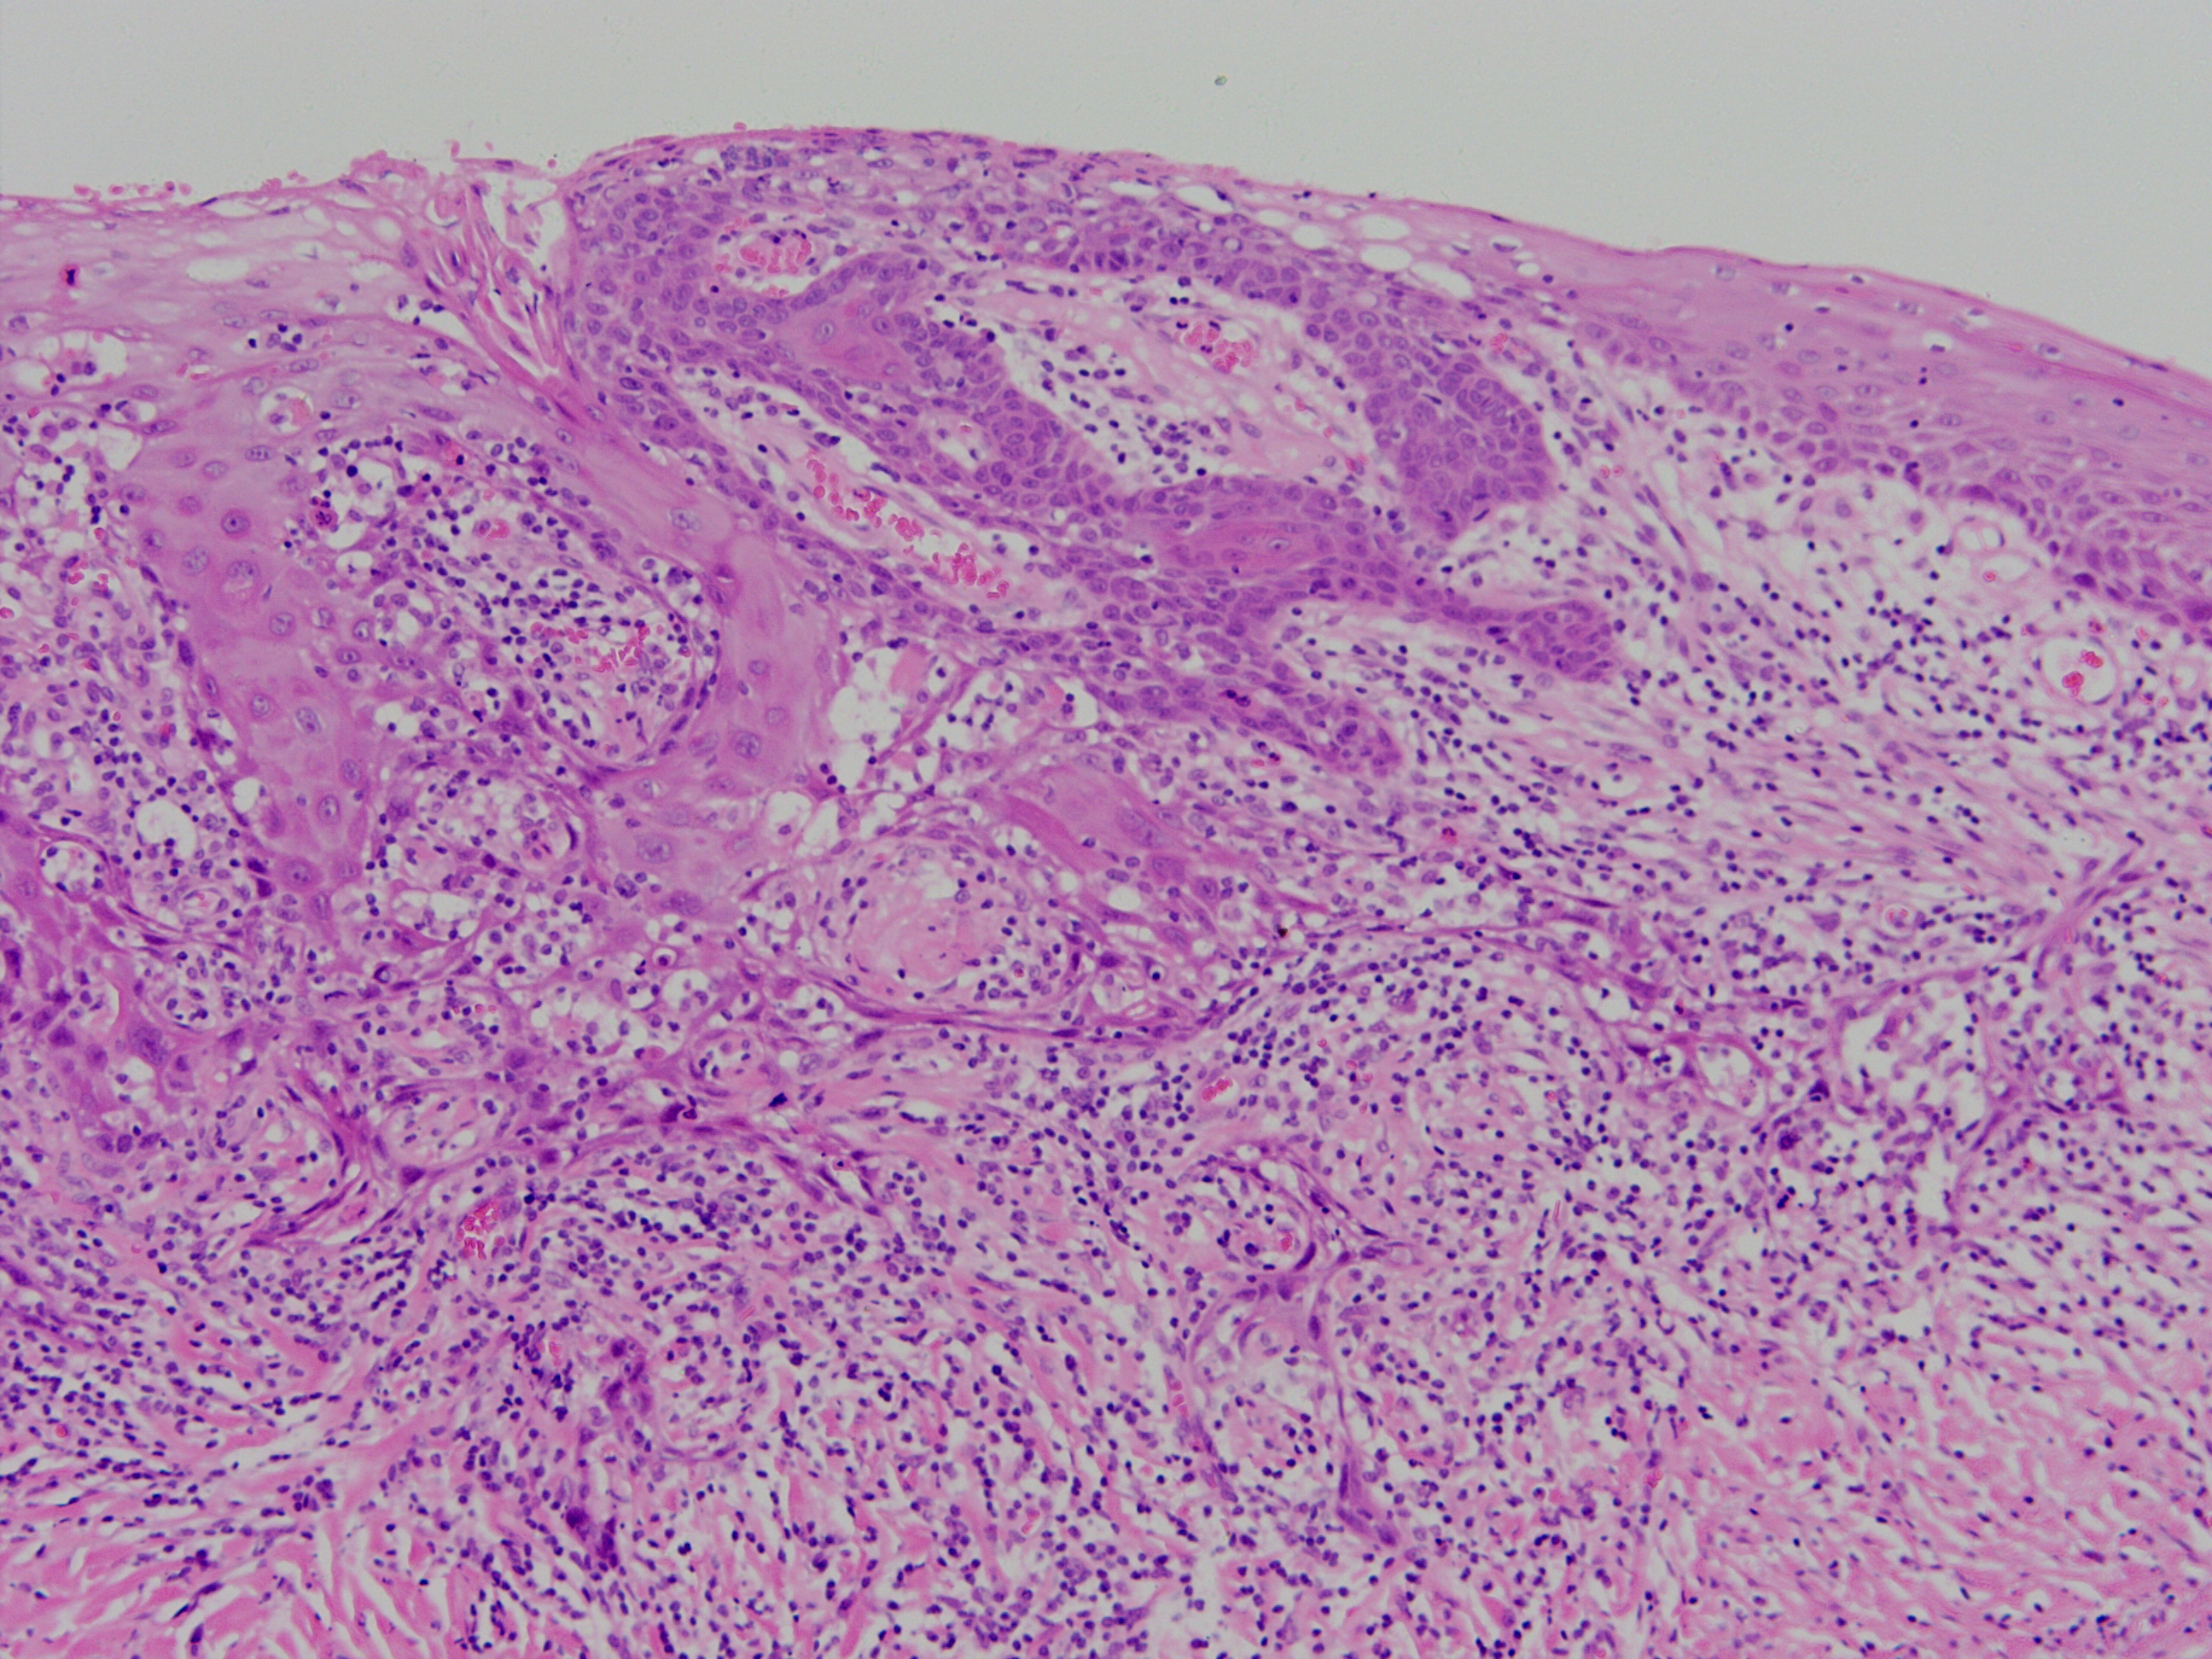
Above: original magnification x100.
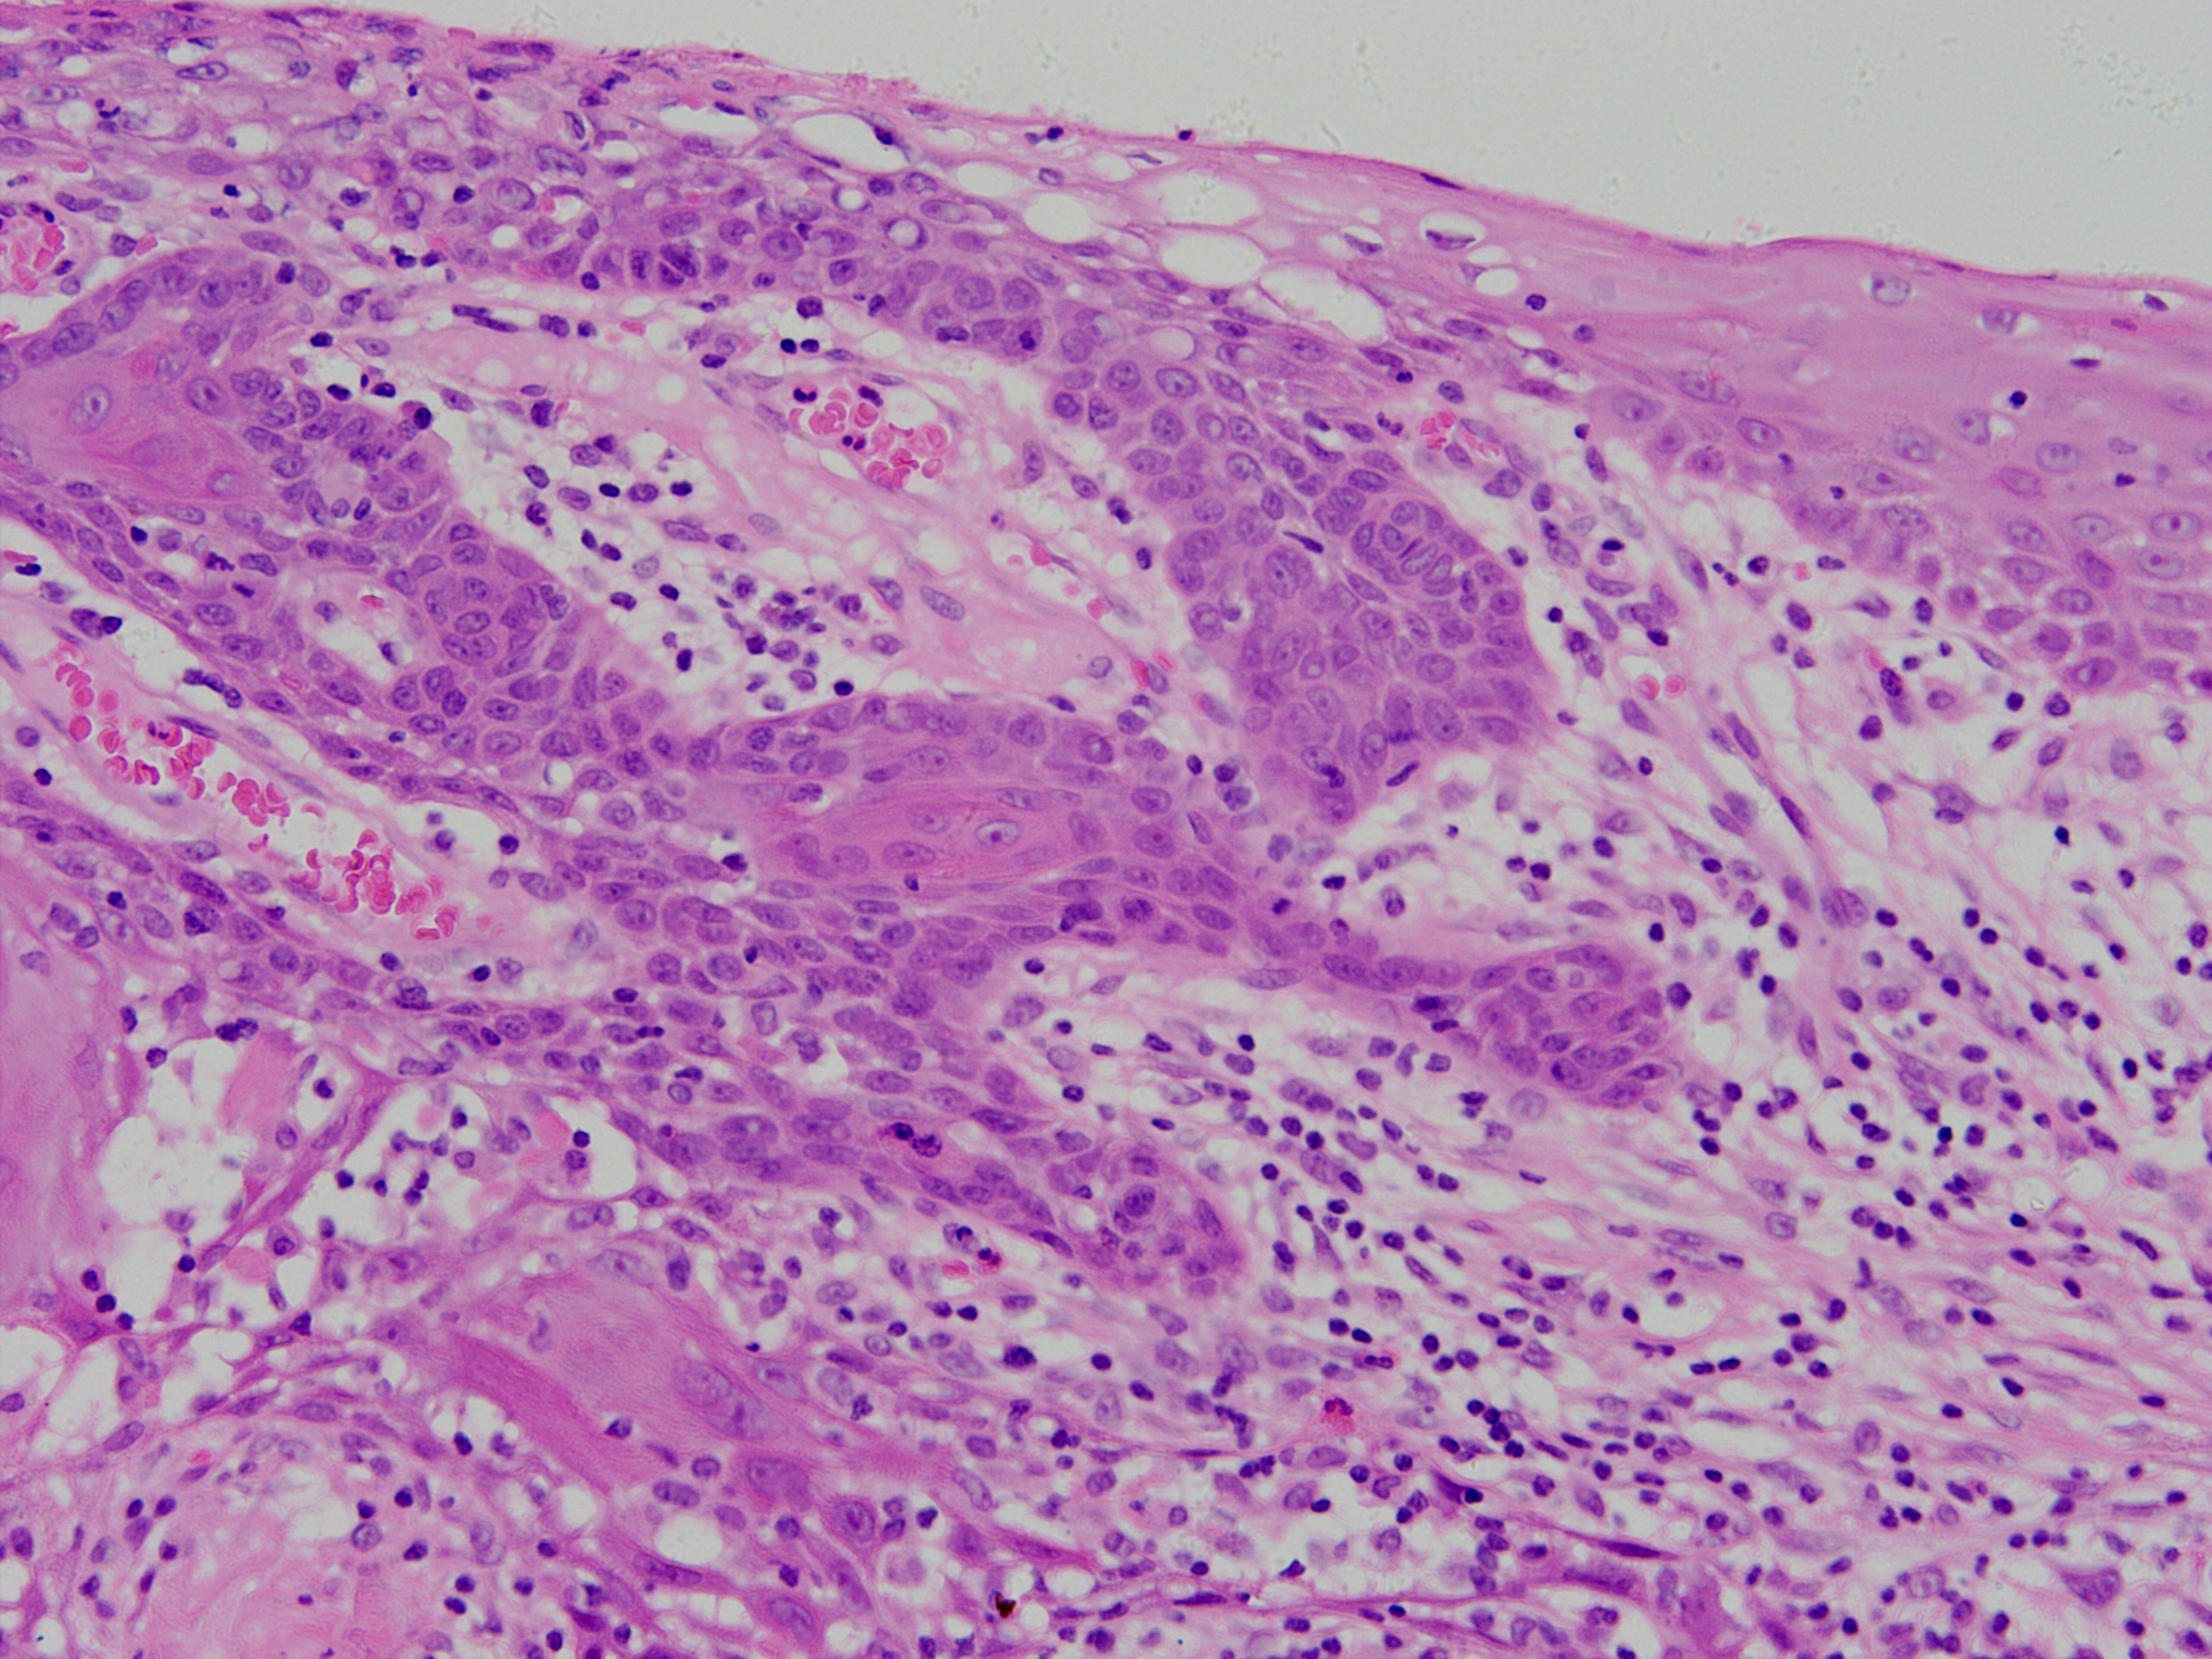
Above: original magnification x200.
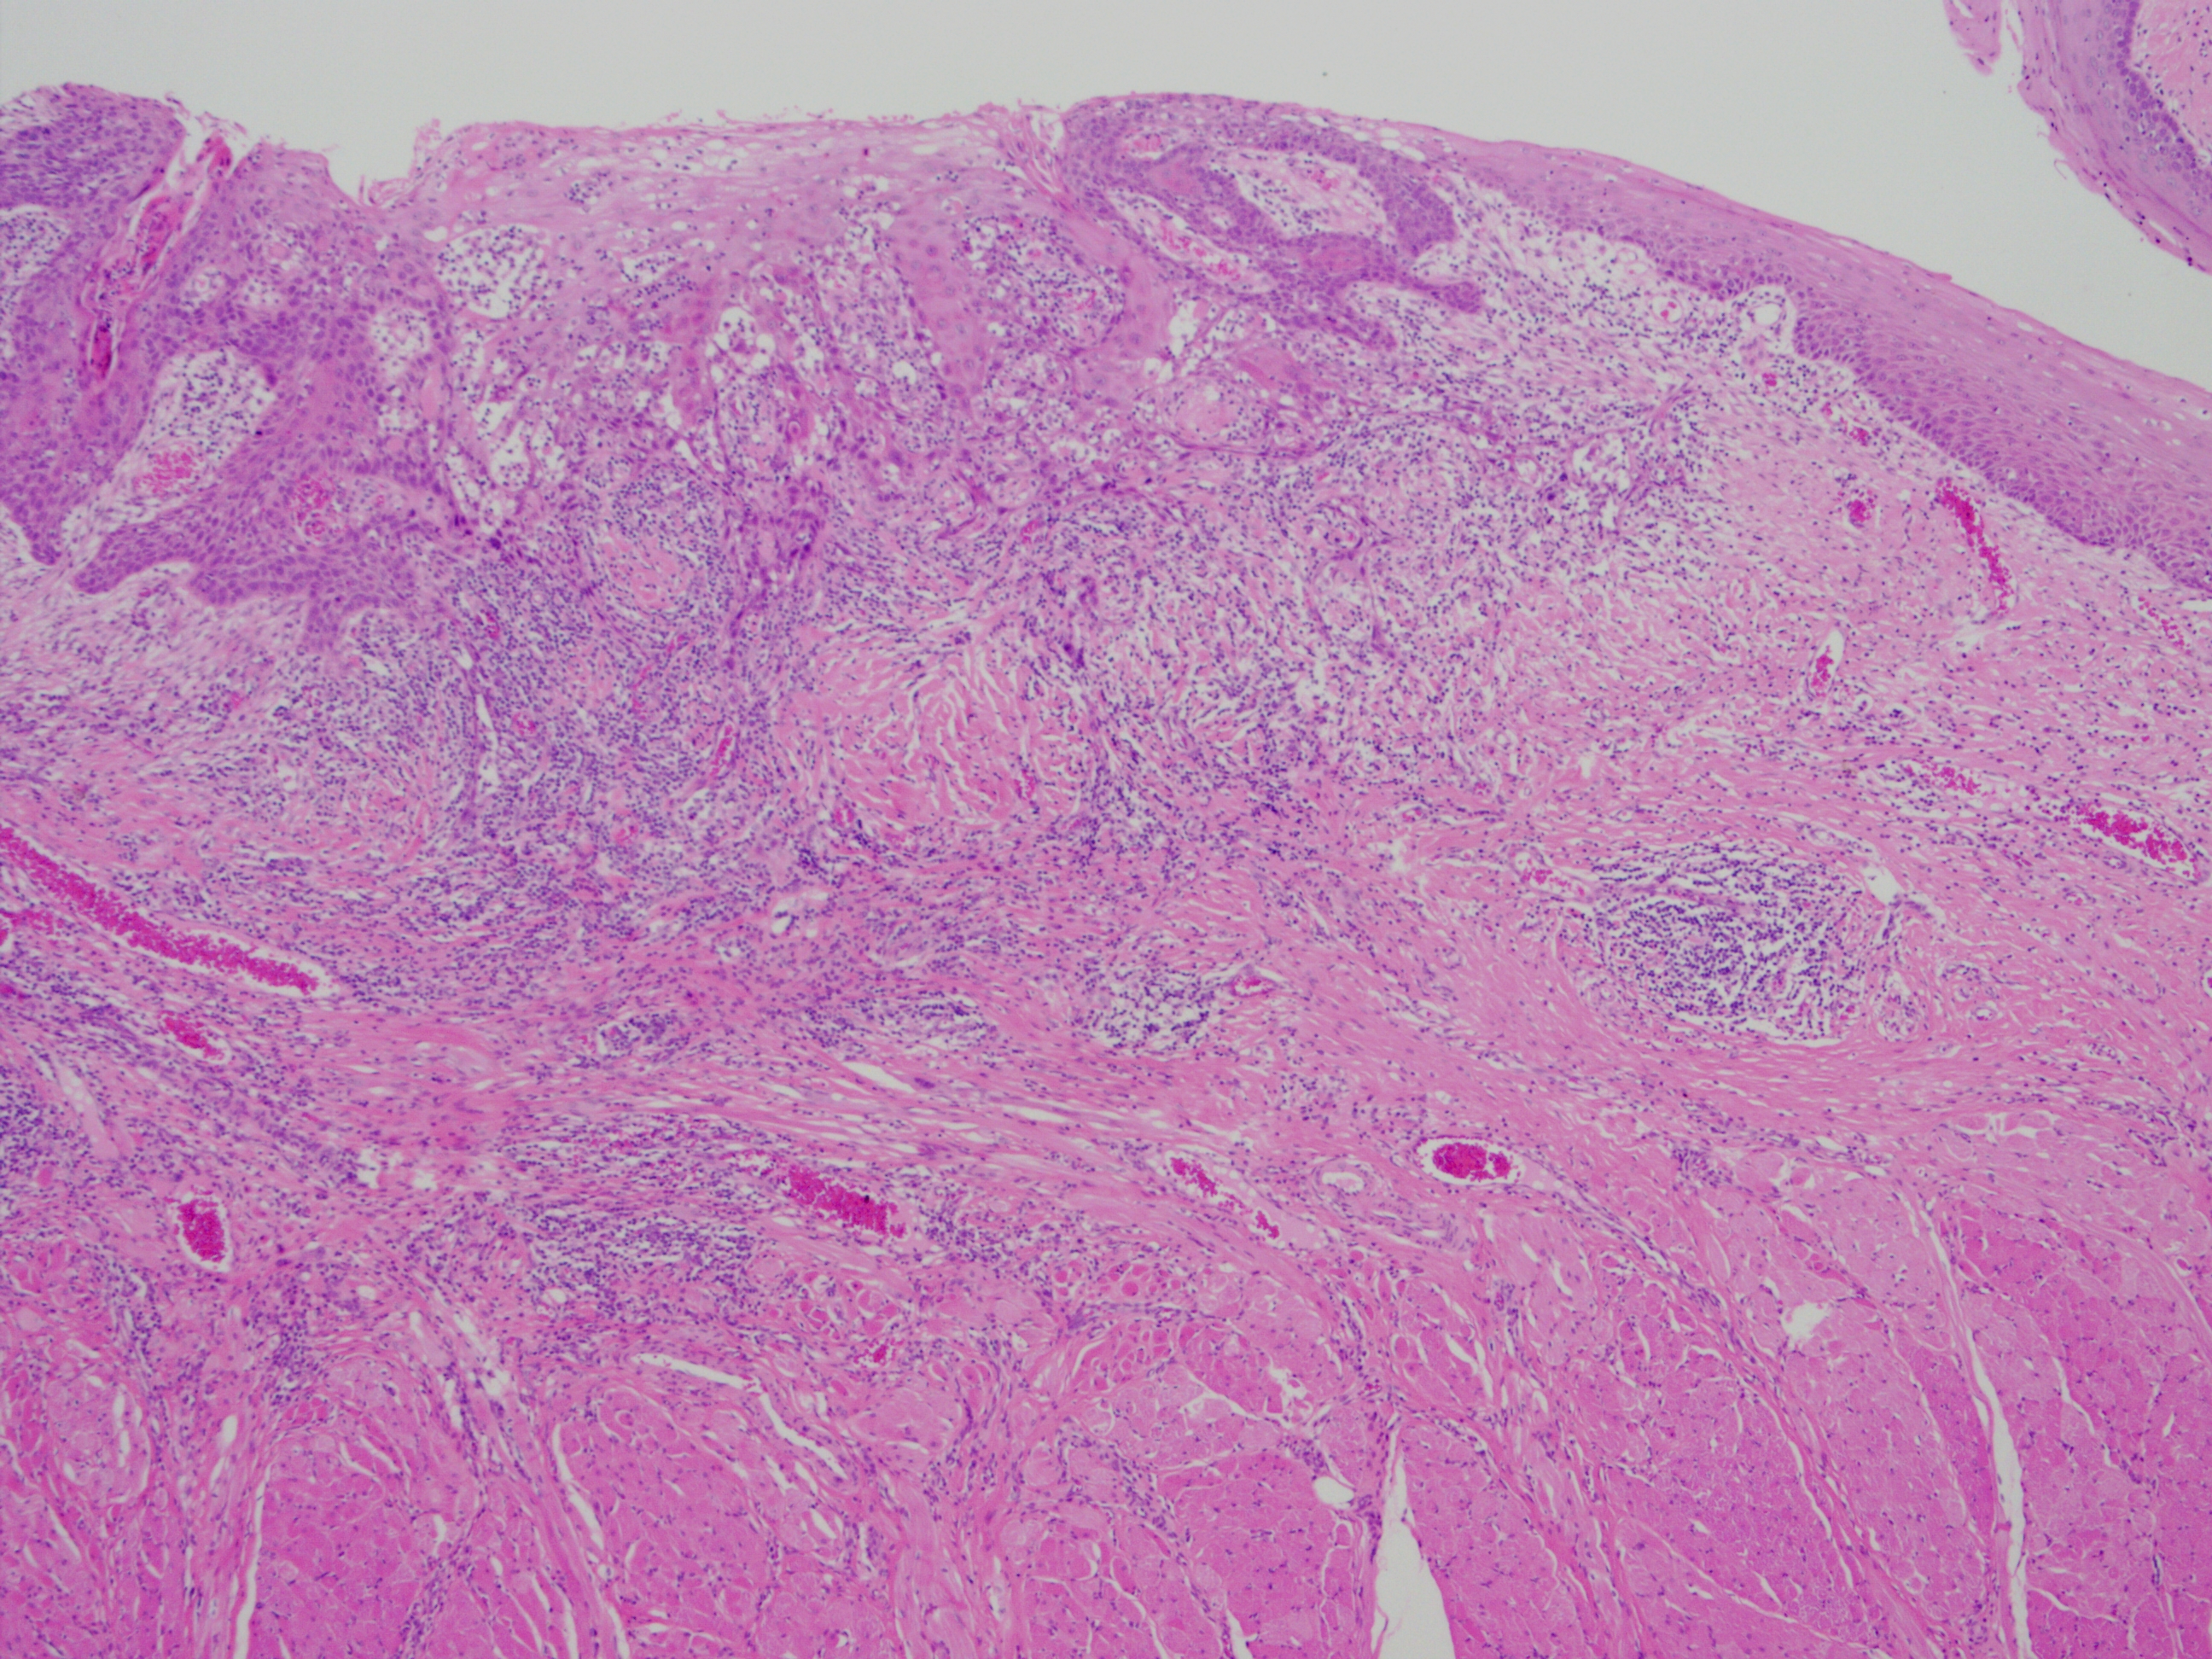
Above: original magnification x40.
Hematoxylin and eosin section from the tongue, with the lesion photographed through the microscope.
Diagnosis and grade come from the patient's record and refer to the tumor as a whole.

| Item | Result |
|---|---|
| Diagnosis | squamous cell carcinoma |
| Histologic grade | moderately differentiated |